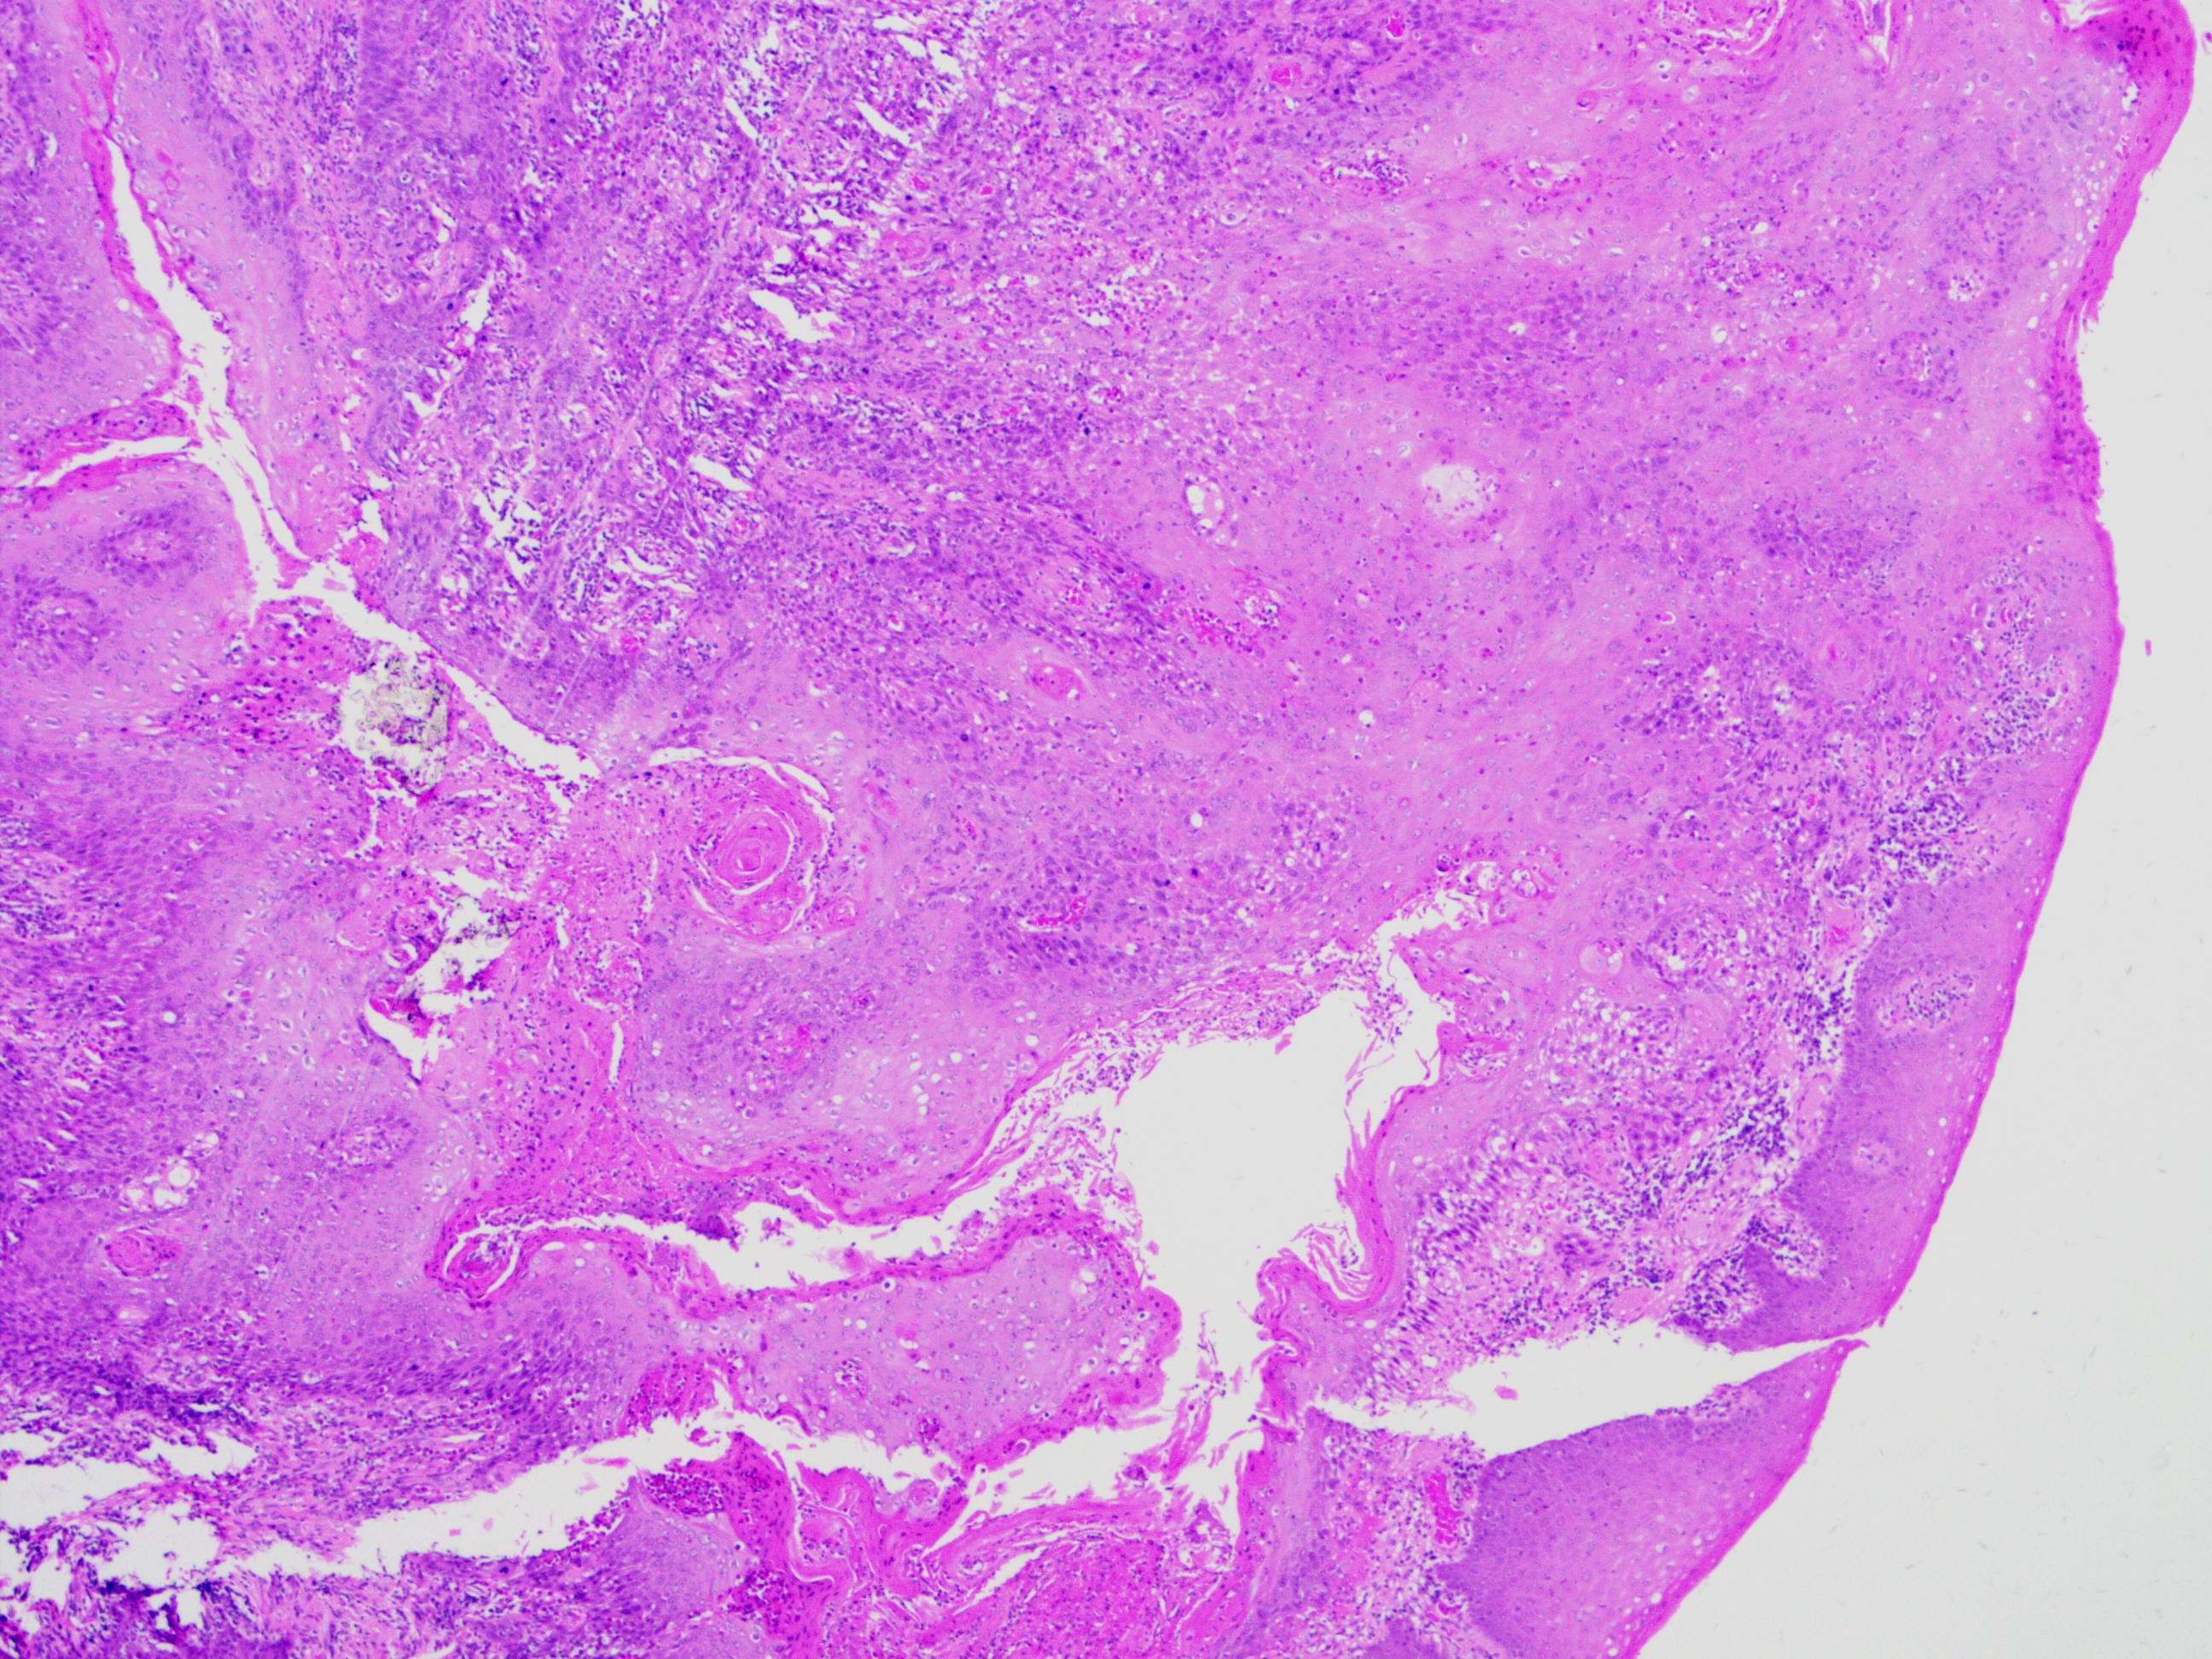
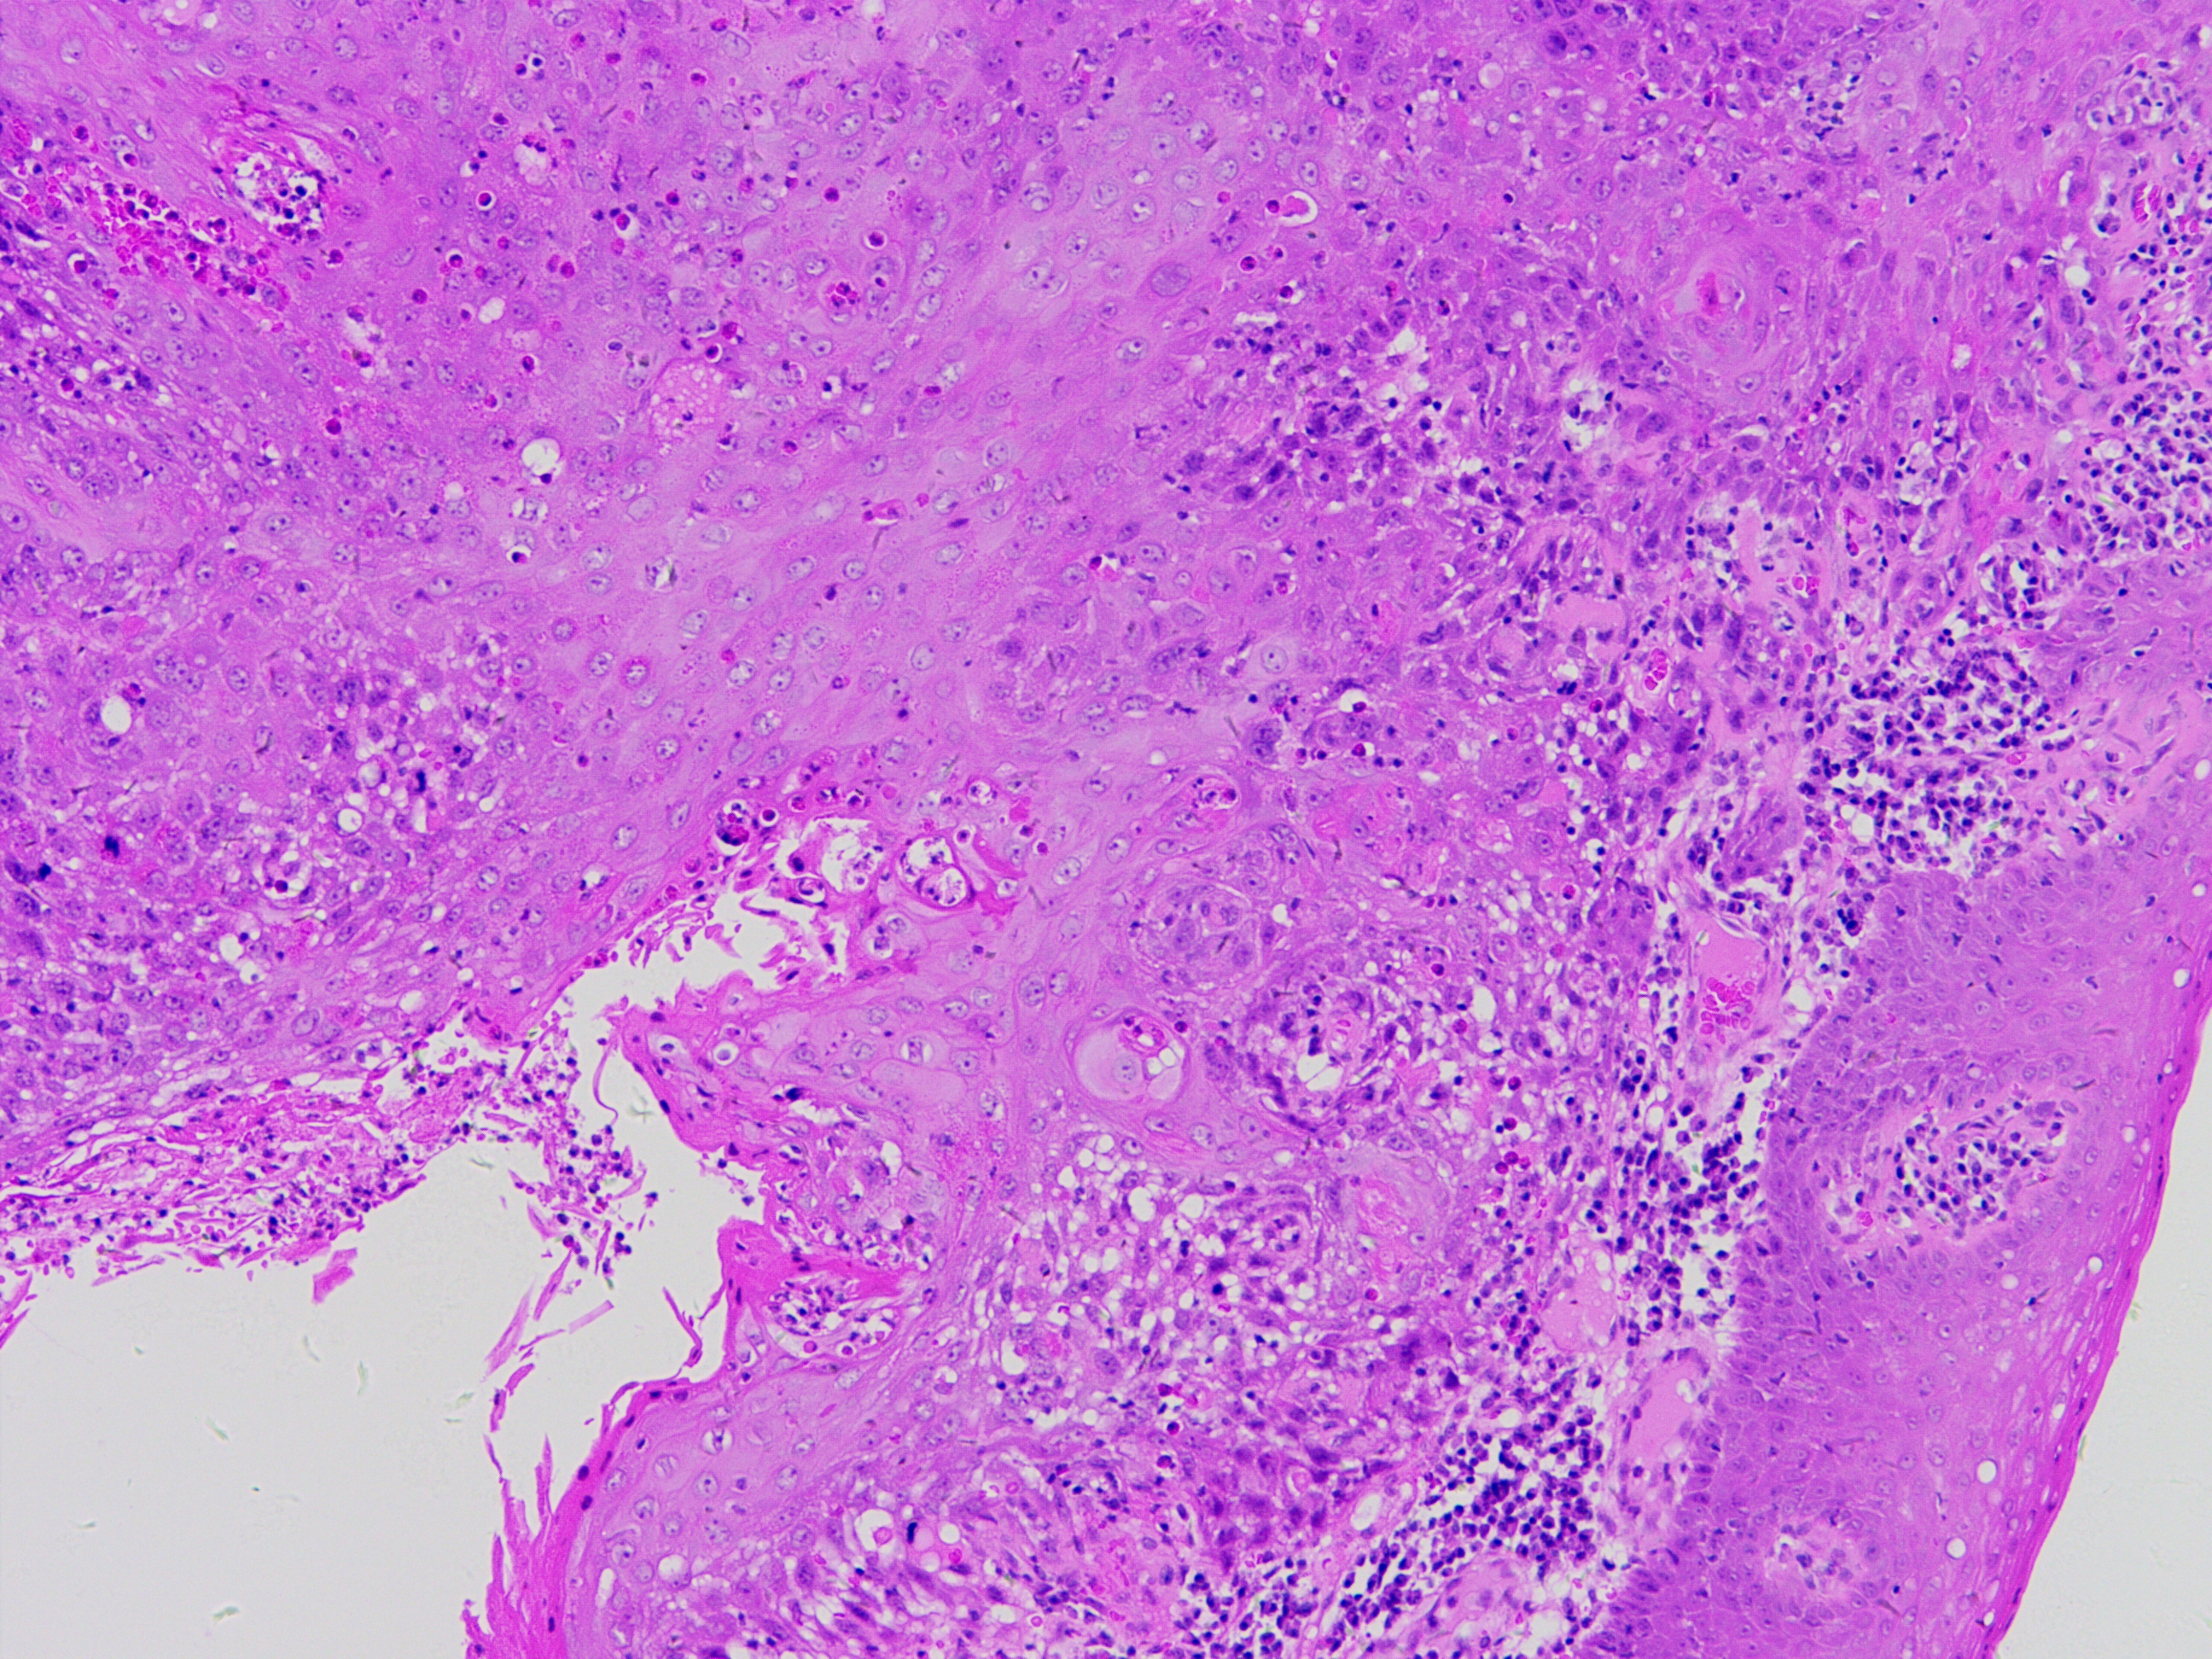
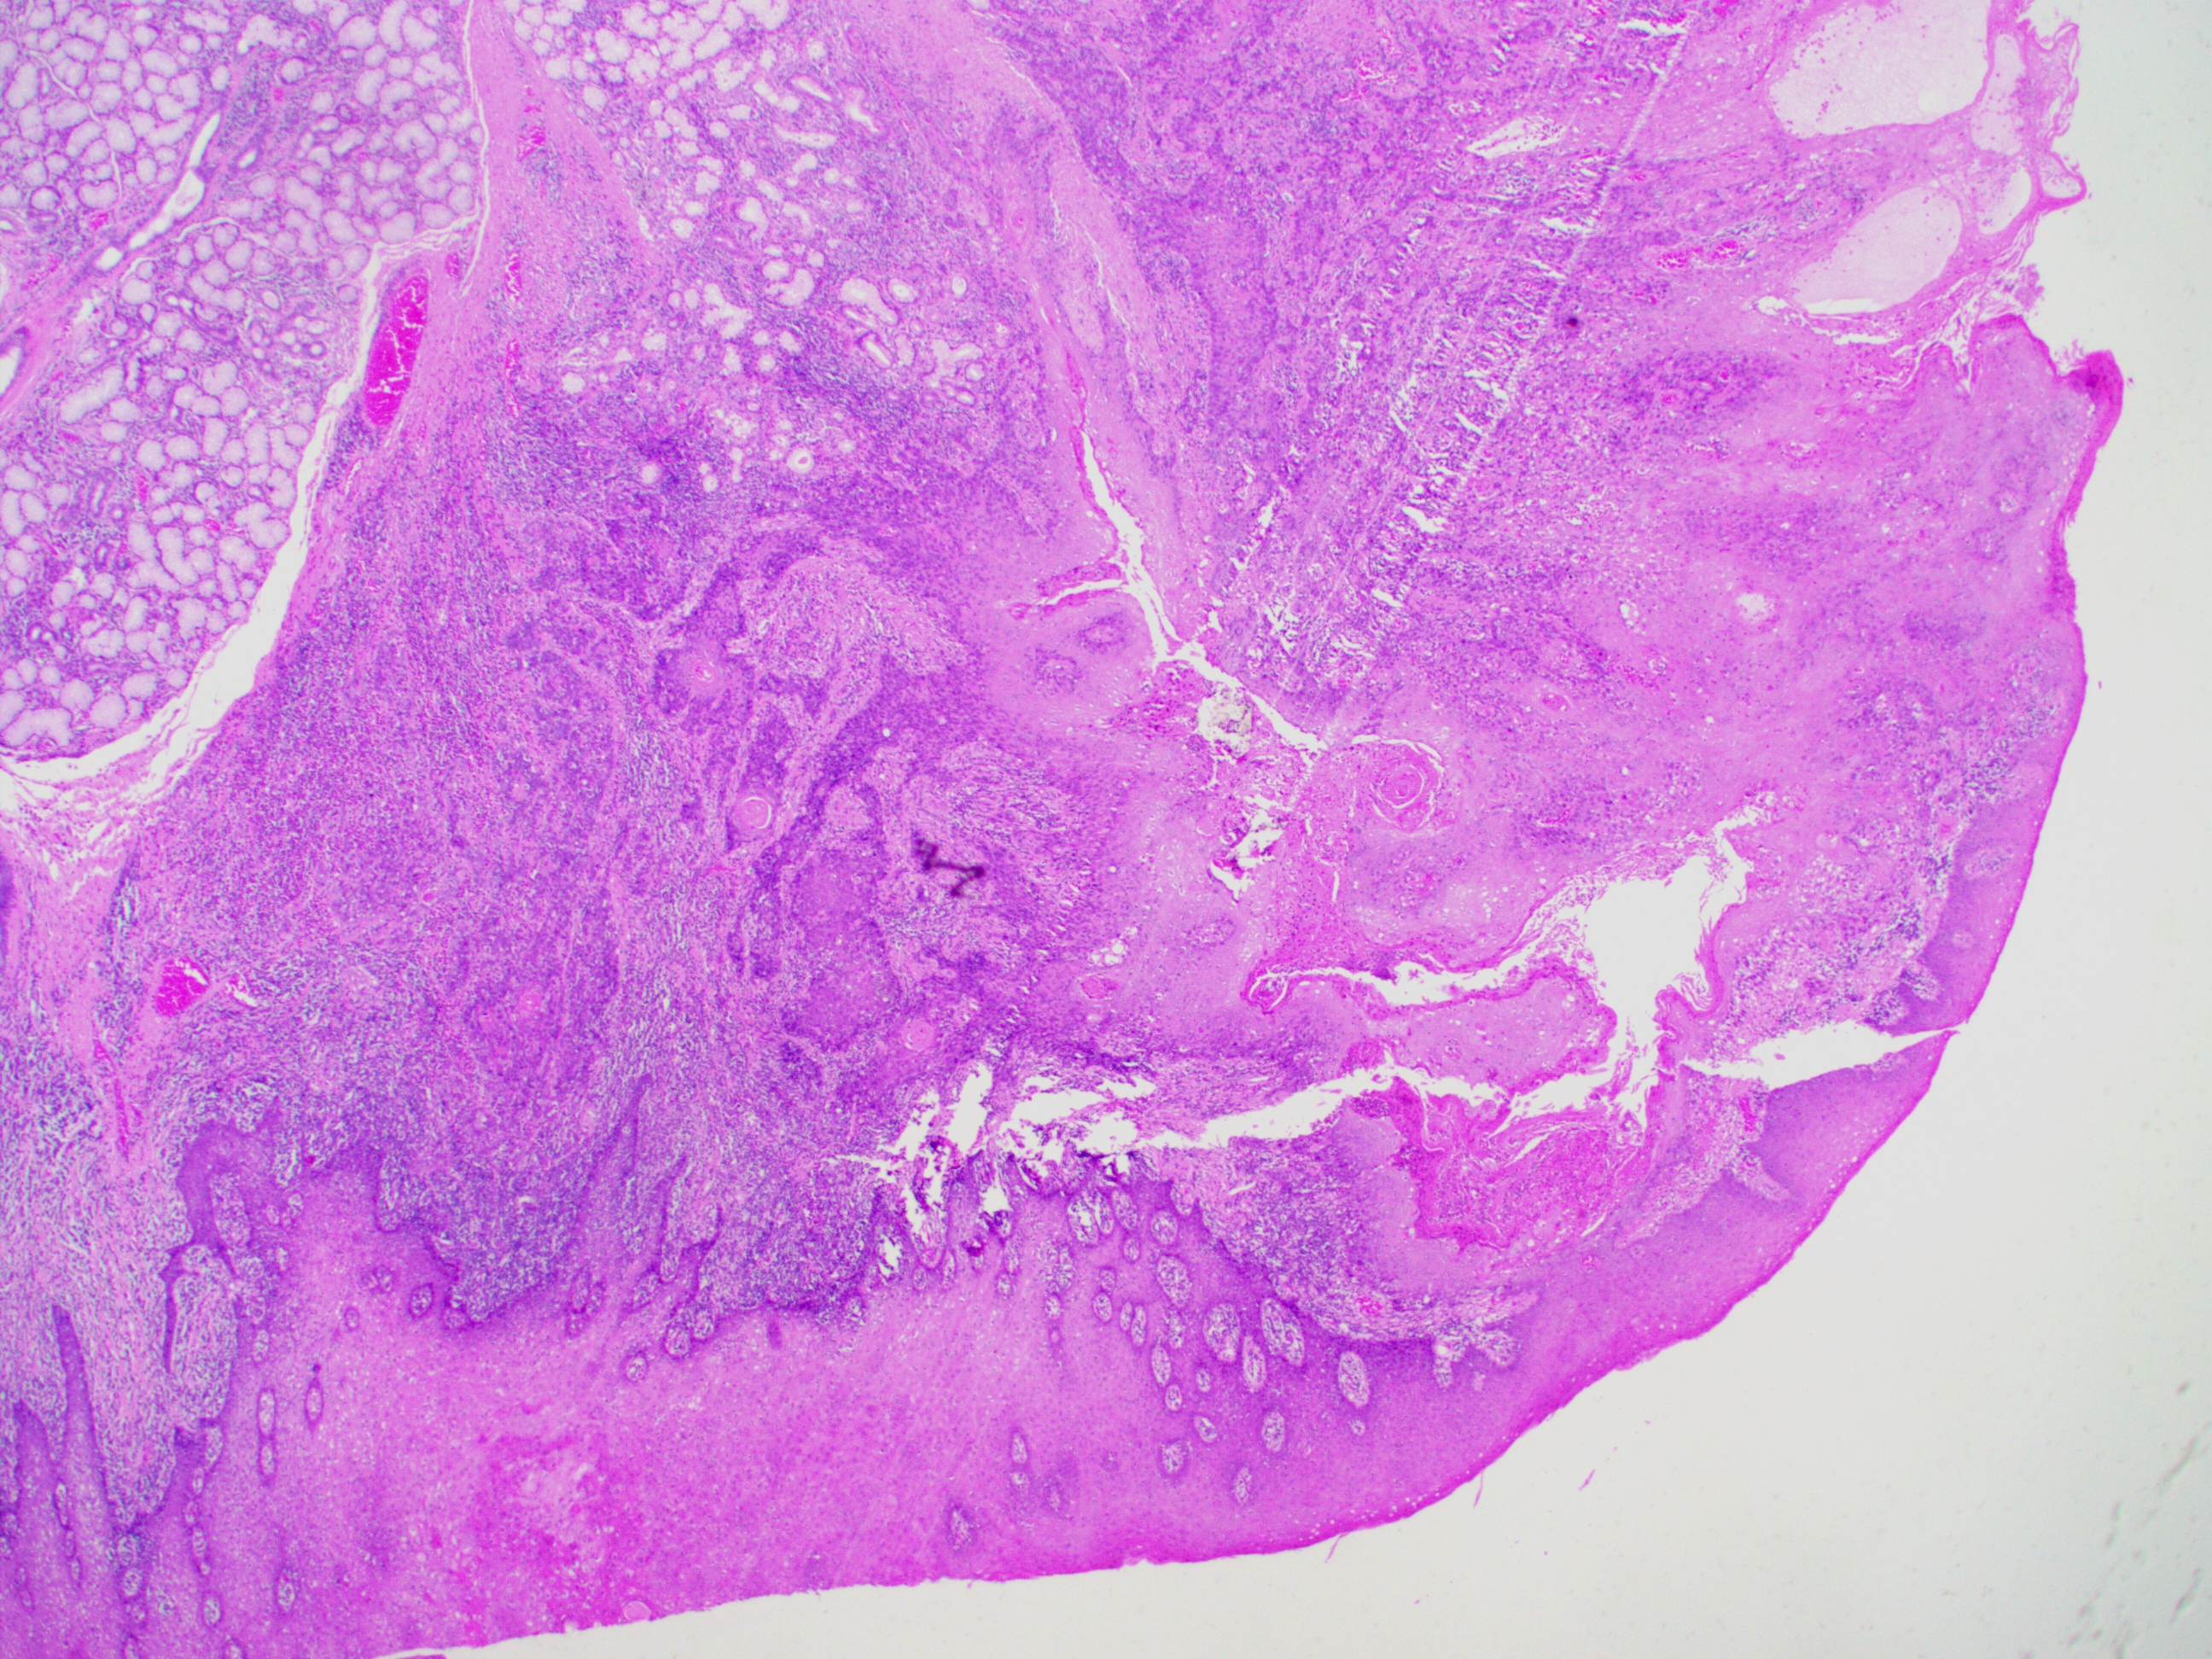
H&E section from the gingiva or jaw showing the lesion at total magnifications of 40×, 100× and 20×, in that order.
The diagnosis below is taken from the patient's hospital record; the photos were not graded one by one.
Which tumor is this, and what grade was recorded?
Moderately differentiated squamous cell carcinoma (G2).